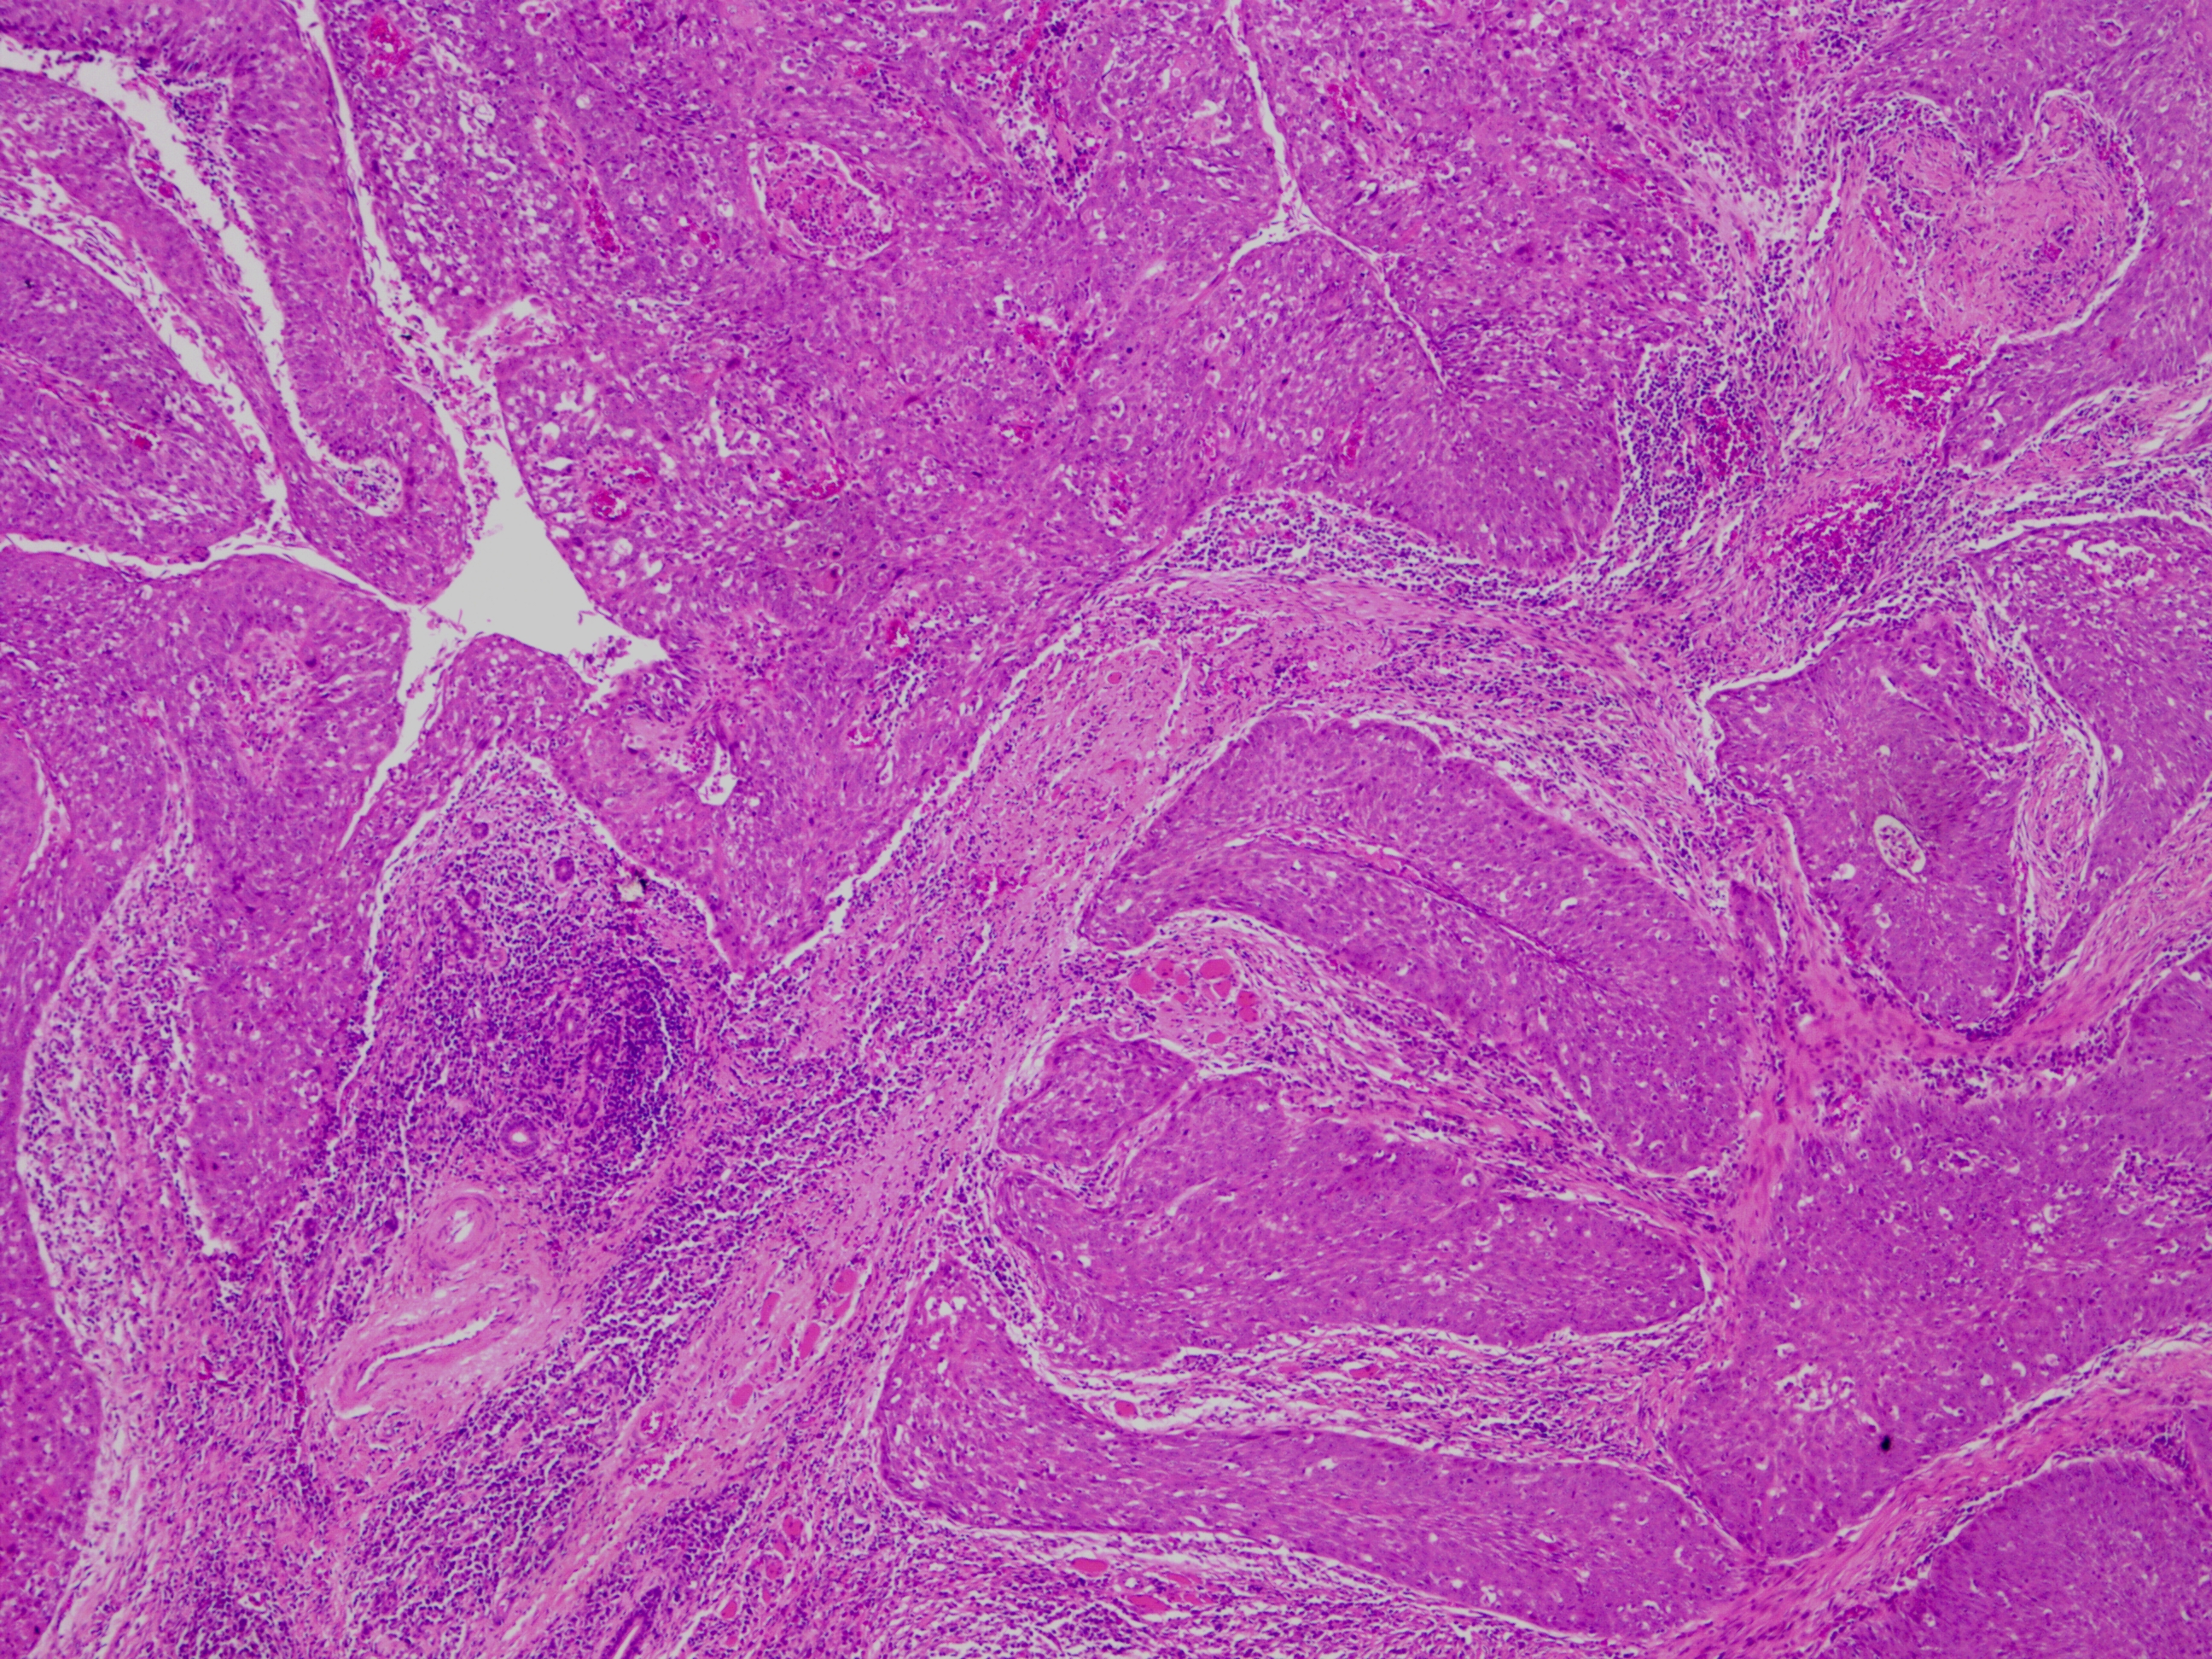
Above: original magnification ×40.
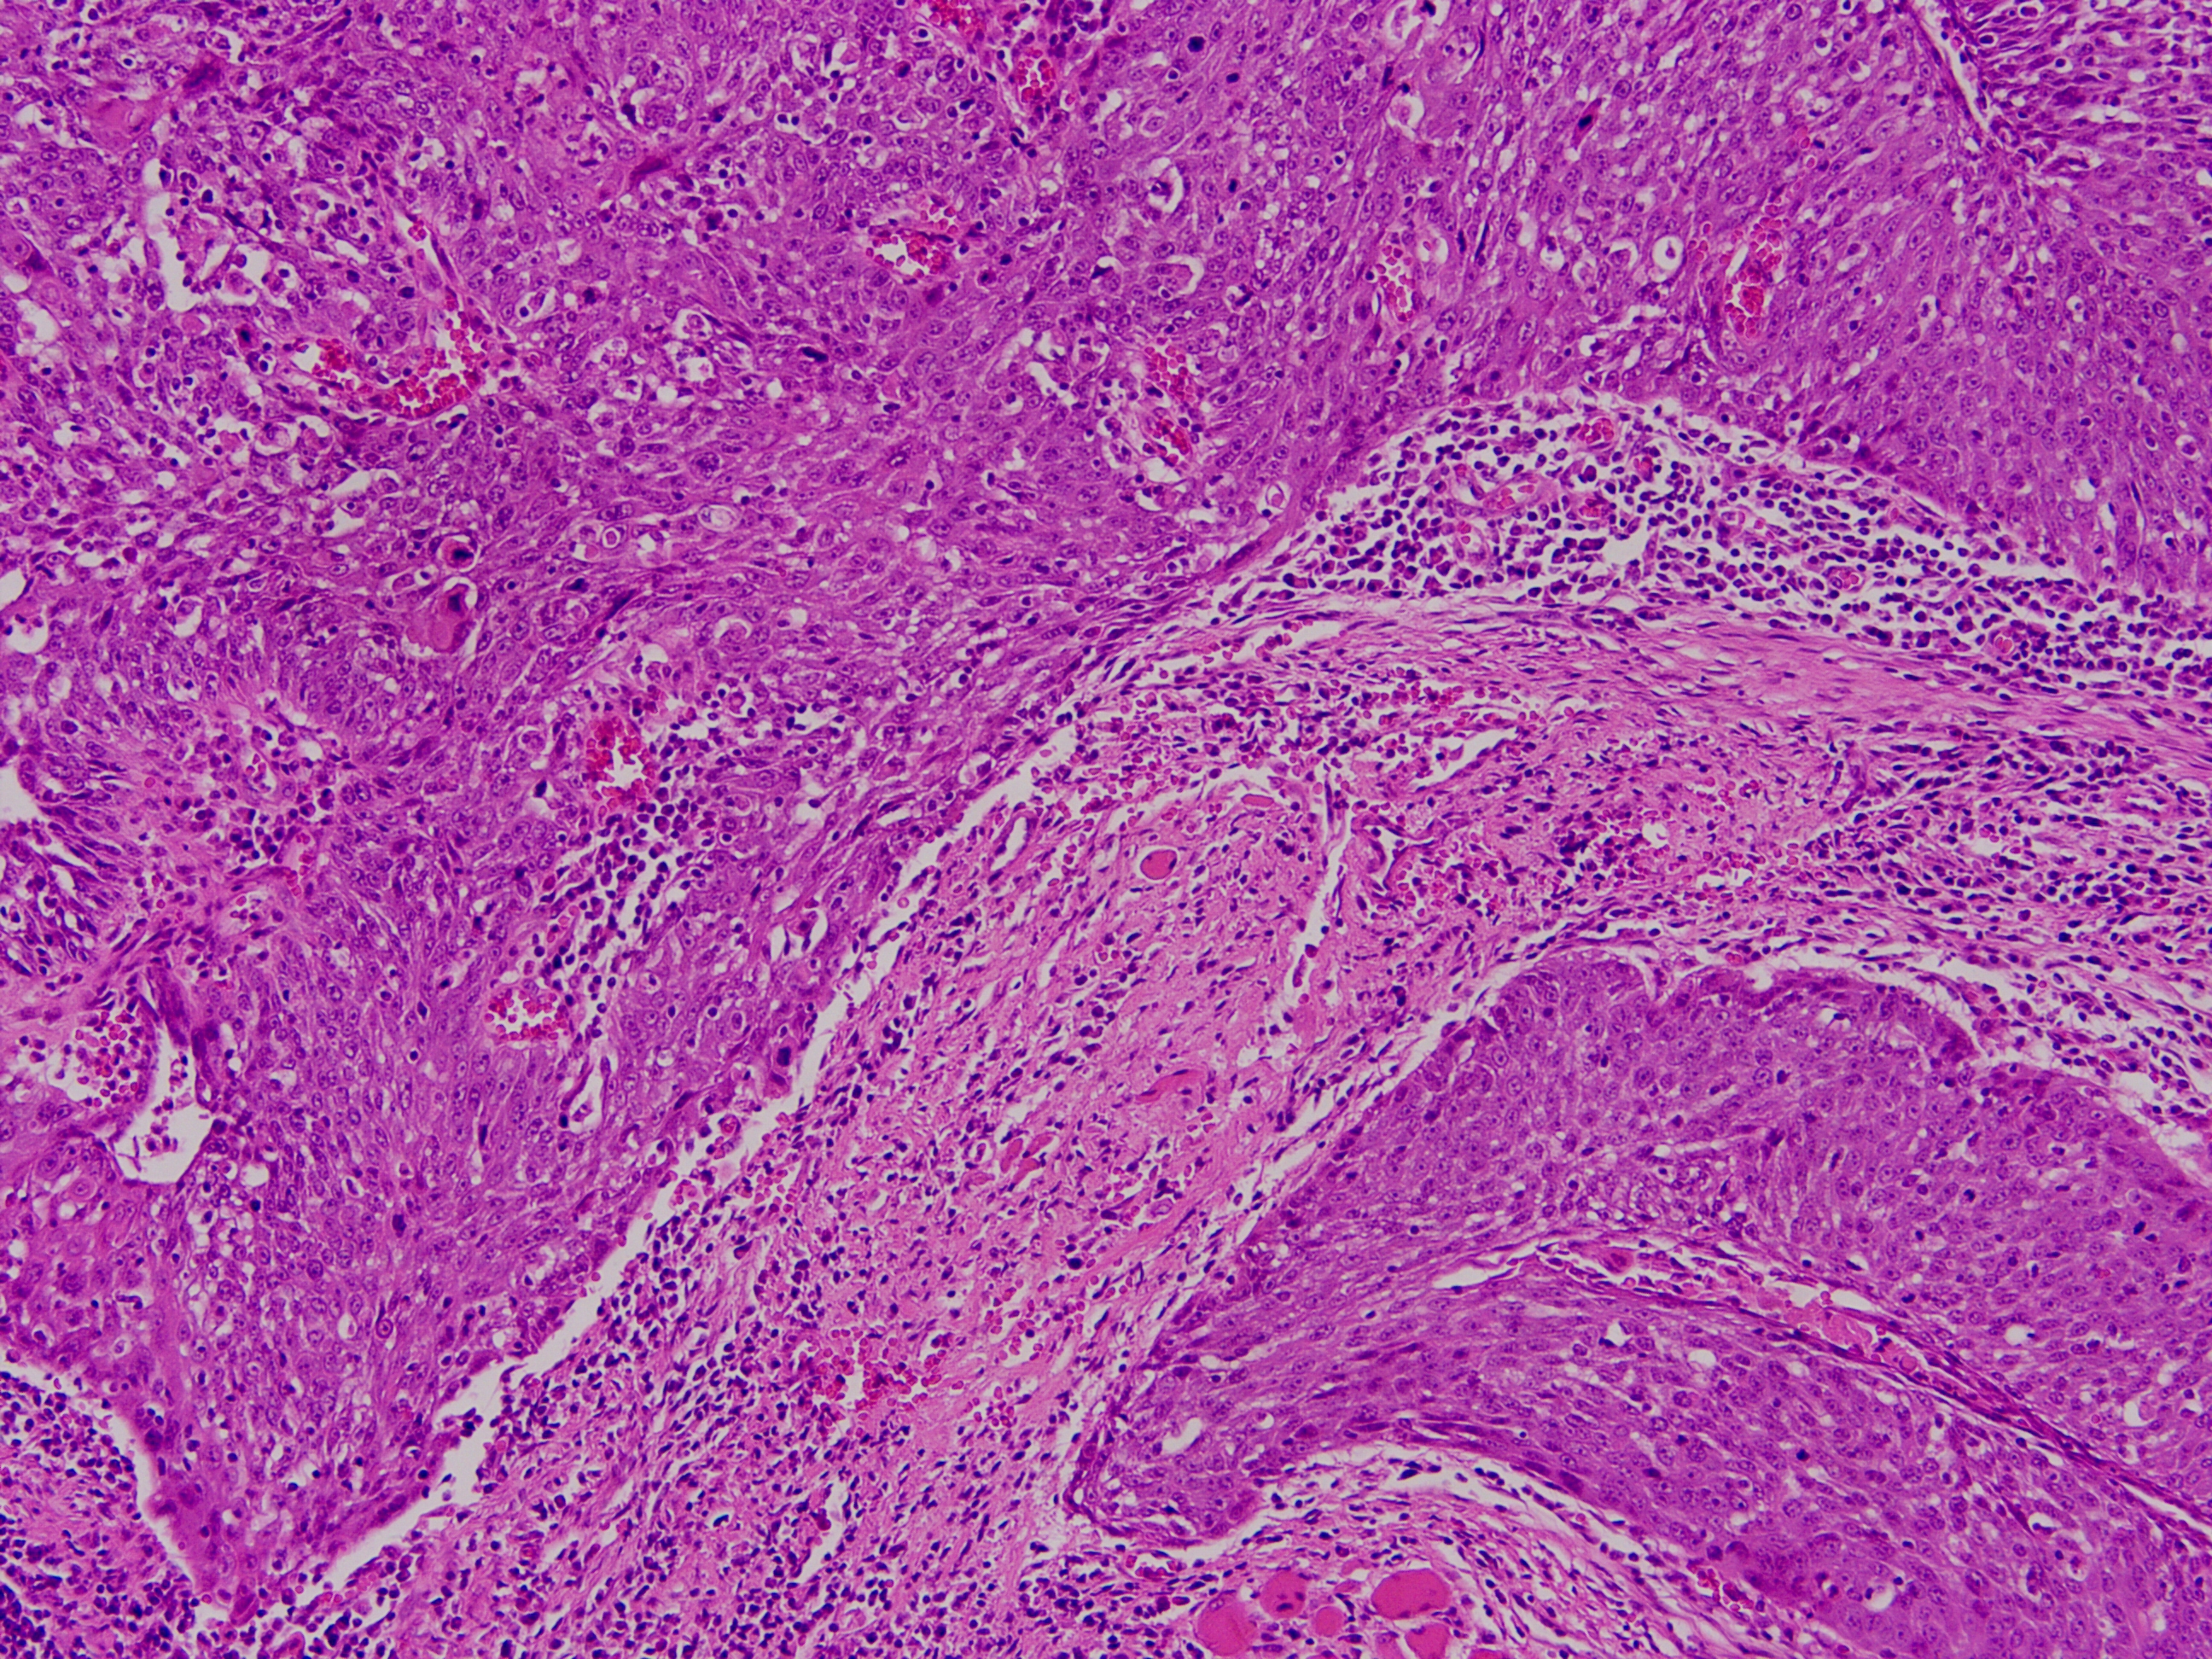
Above: original magnification ×100.
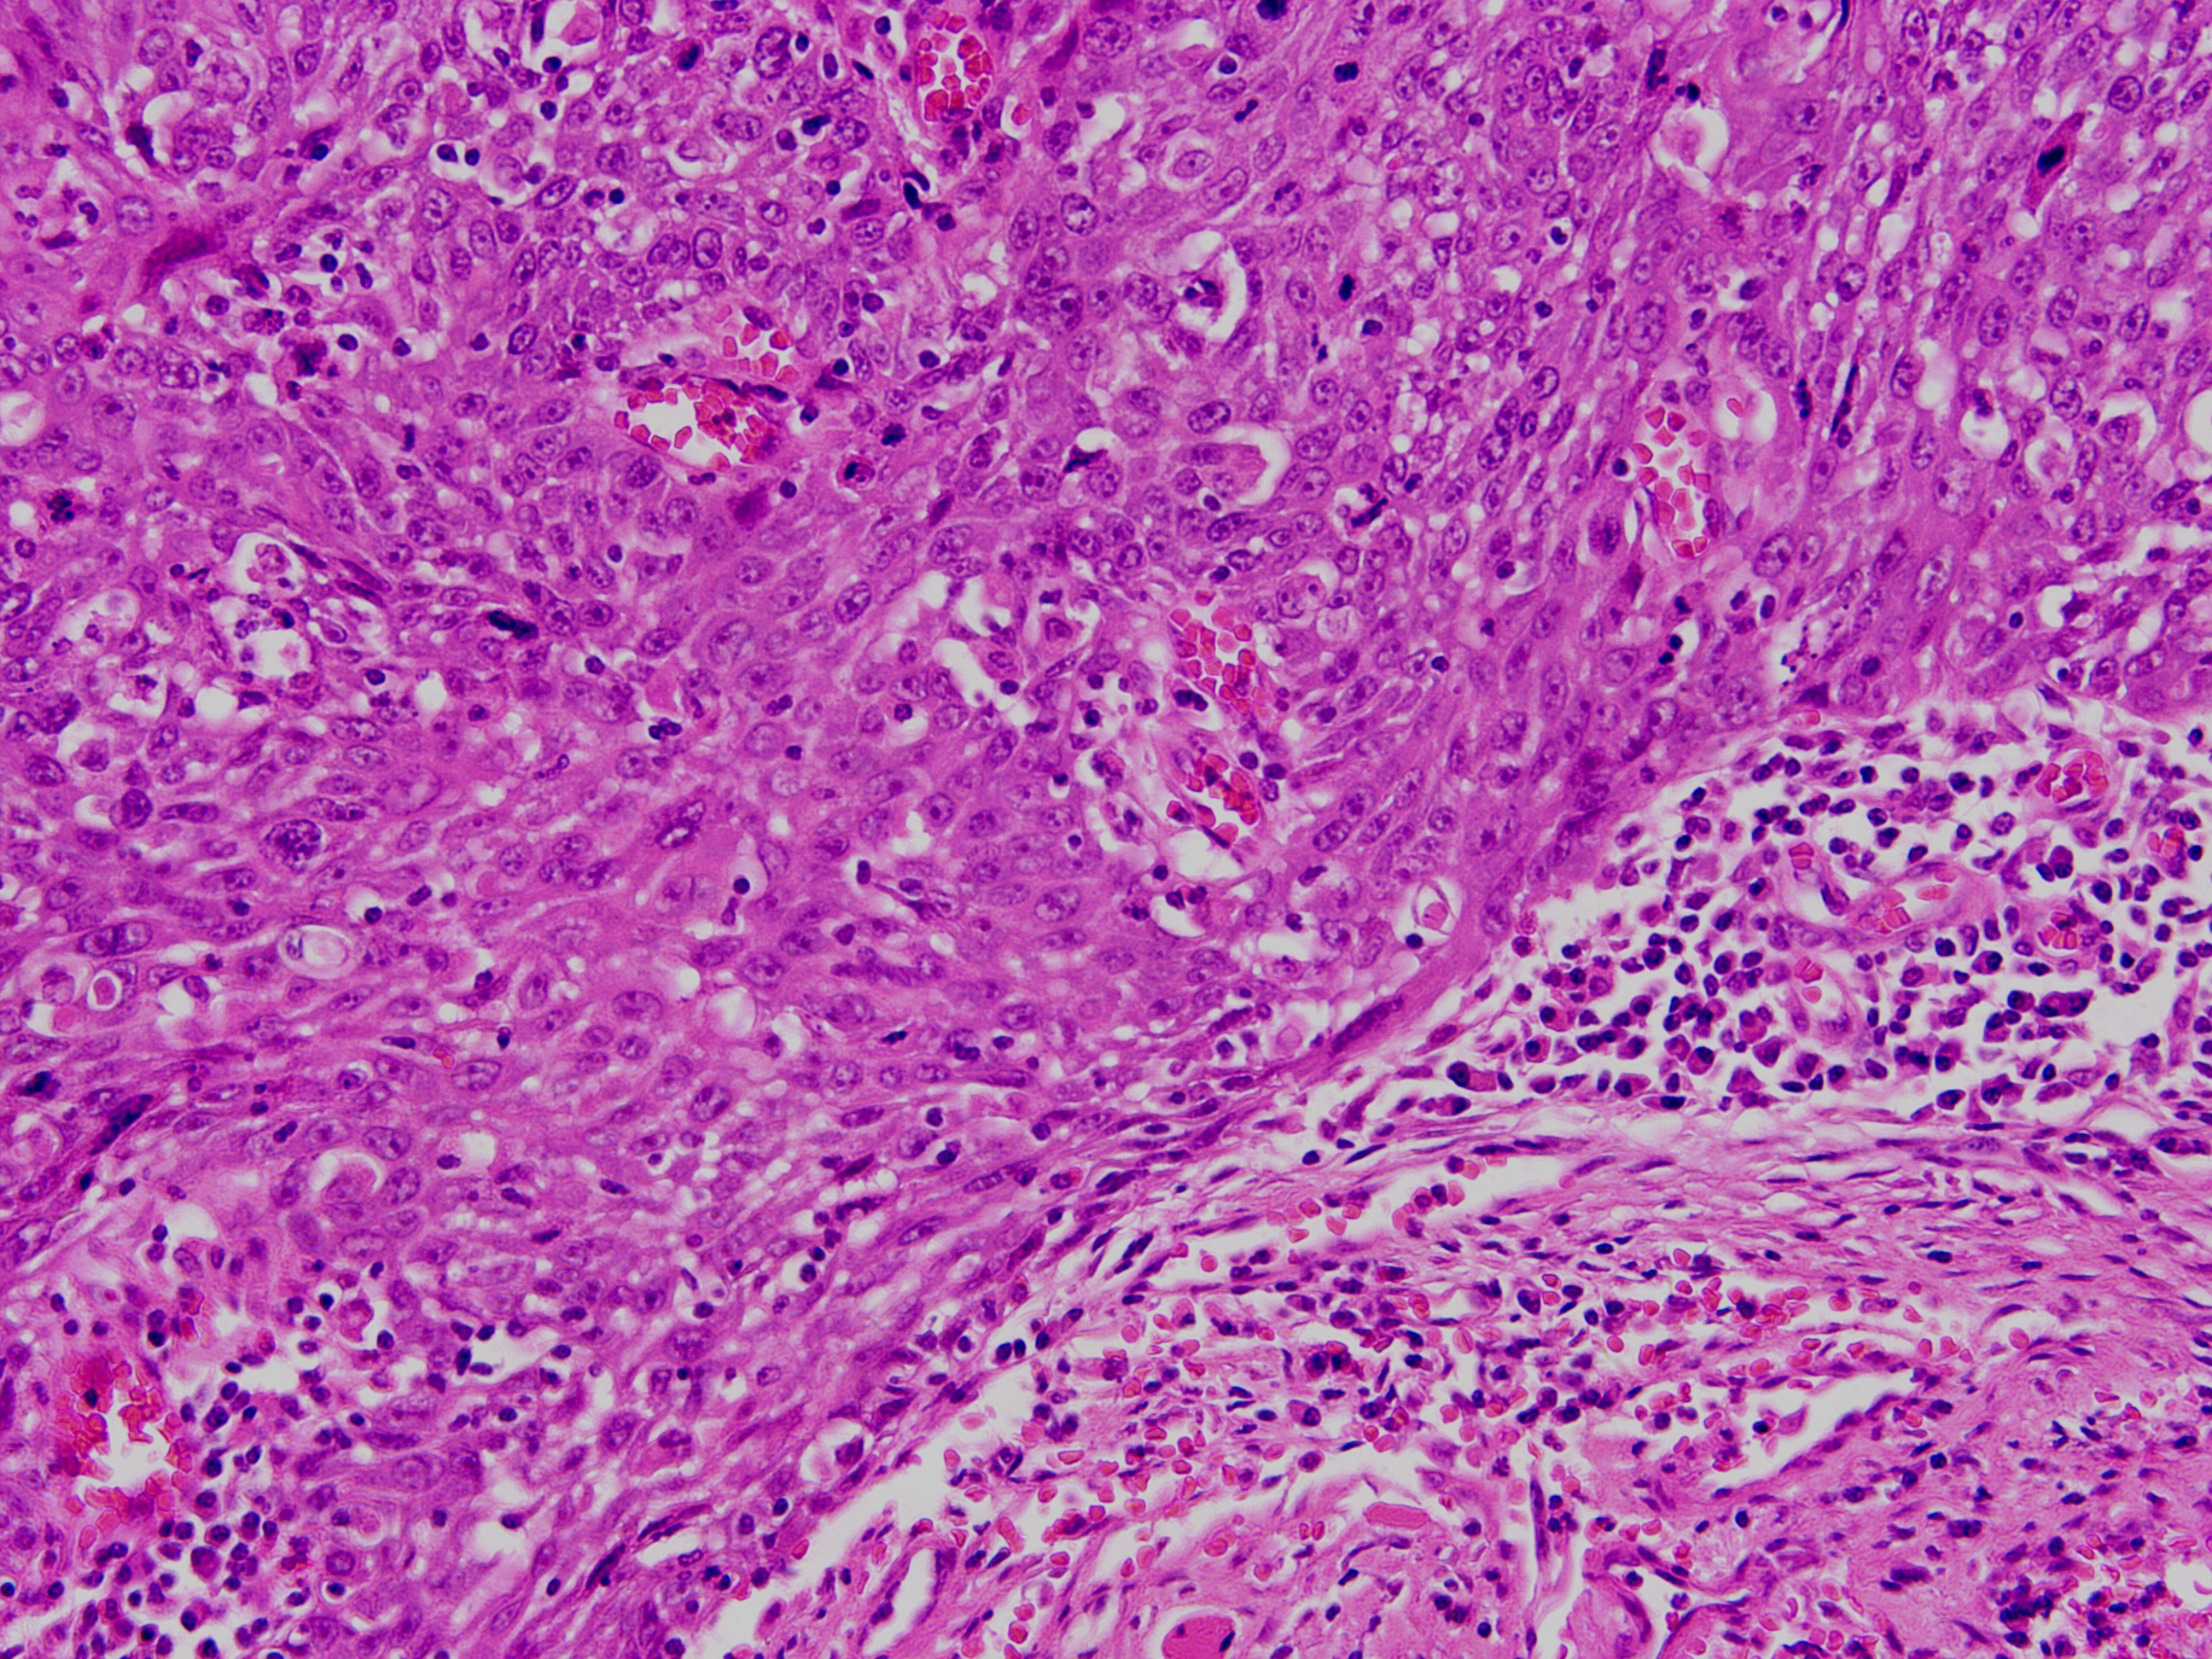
Above: original magnification ×200.
Light microscopy, hematoxylin and eosin stain, tissue from the gingiva or jaw. In view is the core of the tumor.
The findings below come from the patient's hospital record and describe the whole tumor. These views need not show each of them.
Diagnosis: oral squamous cell carcinoma
Tumor differentiation: moderately differentiated
Perineural invasion: none recorded
Vascular invasion: none recorded
Metastasis to head and neck lymph nodes: none recorded
Resection margin: clear of tumor